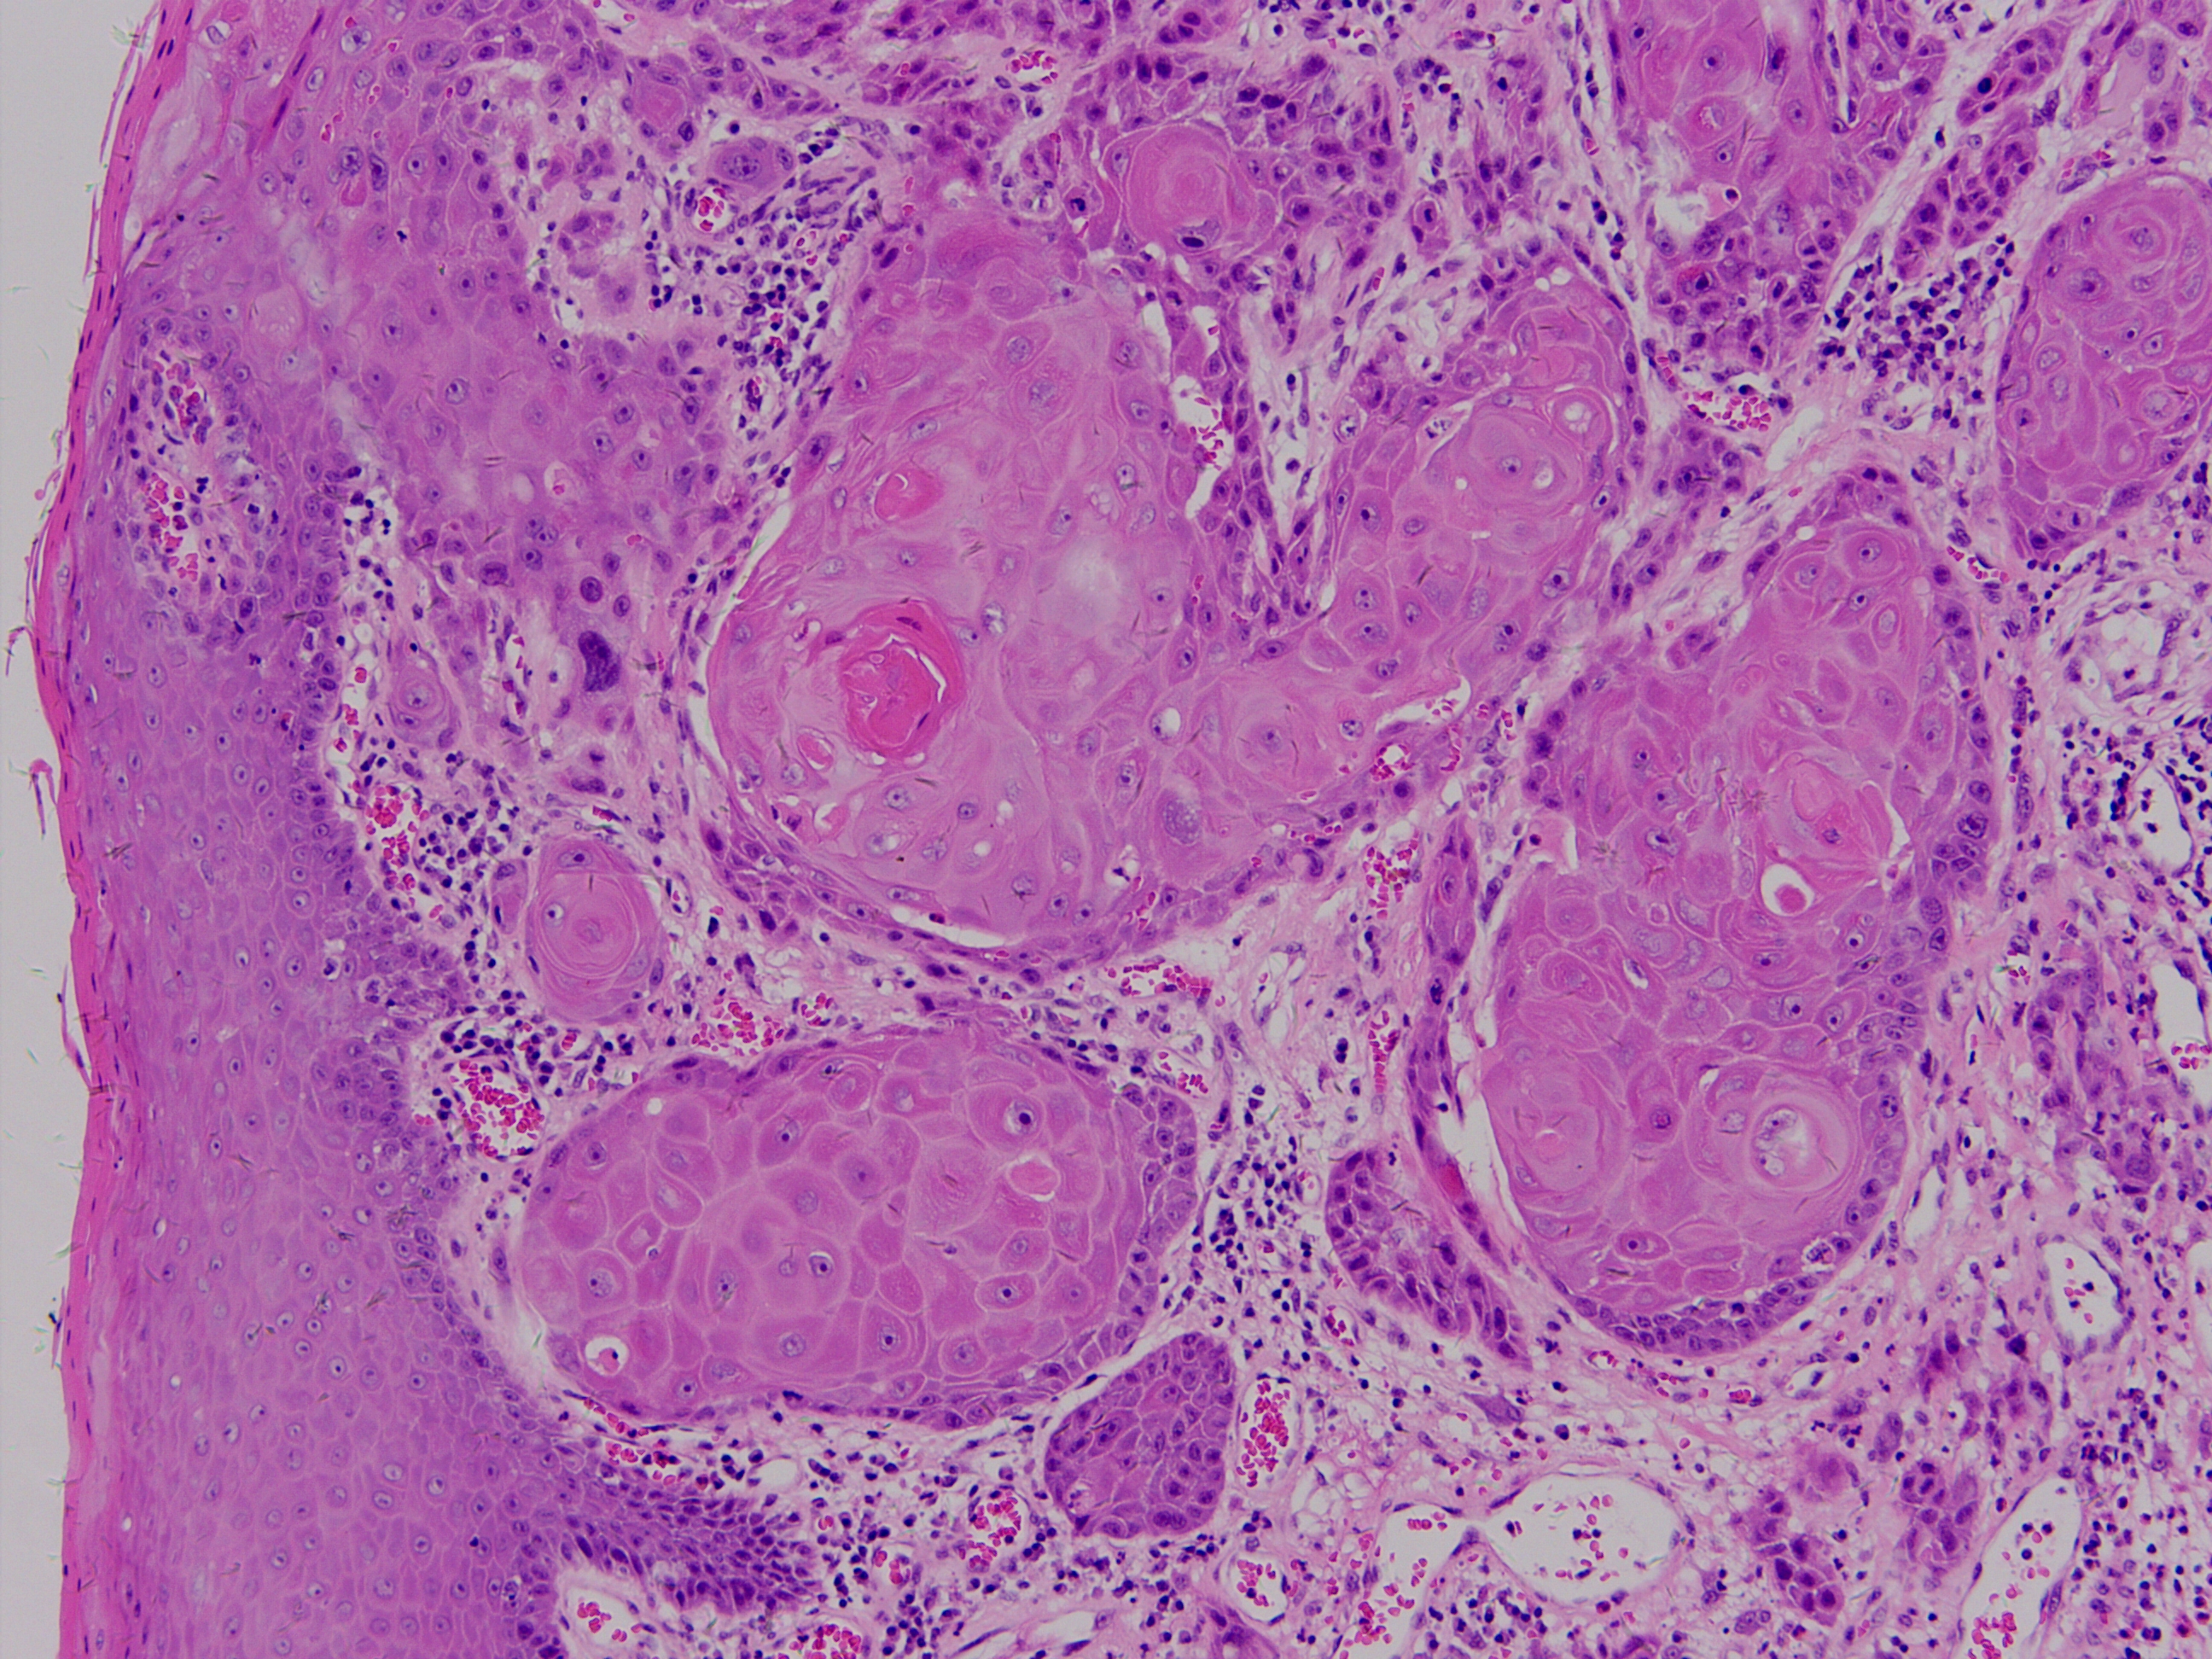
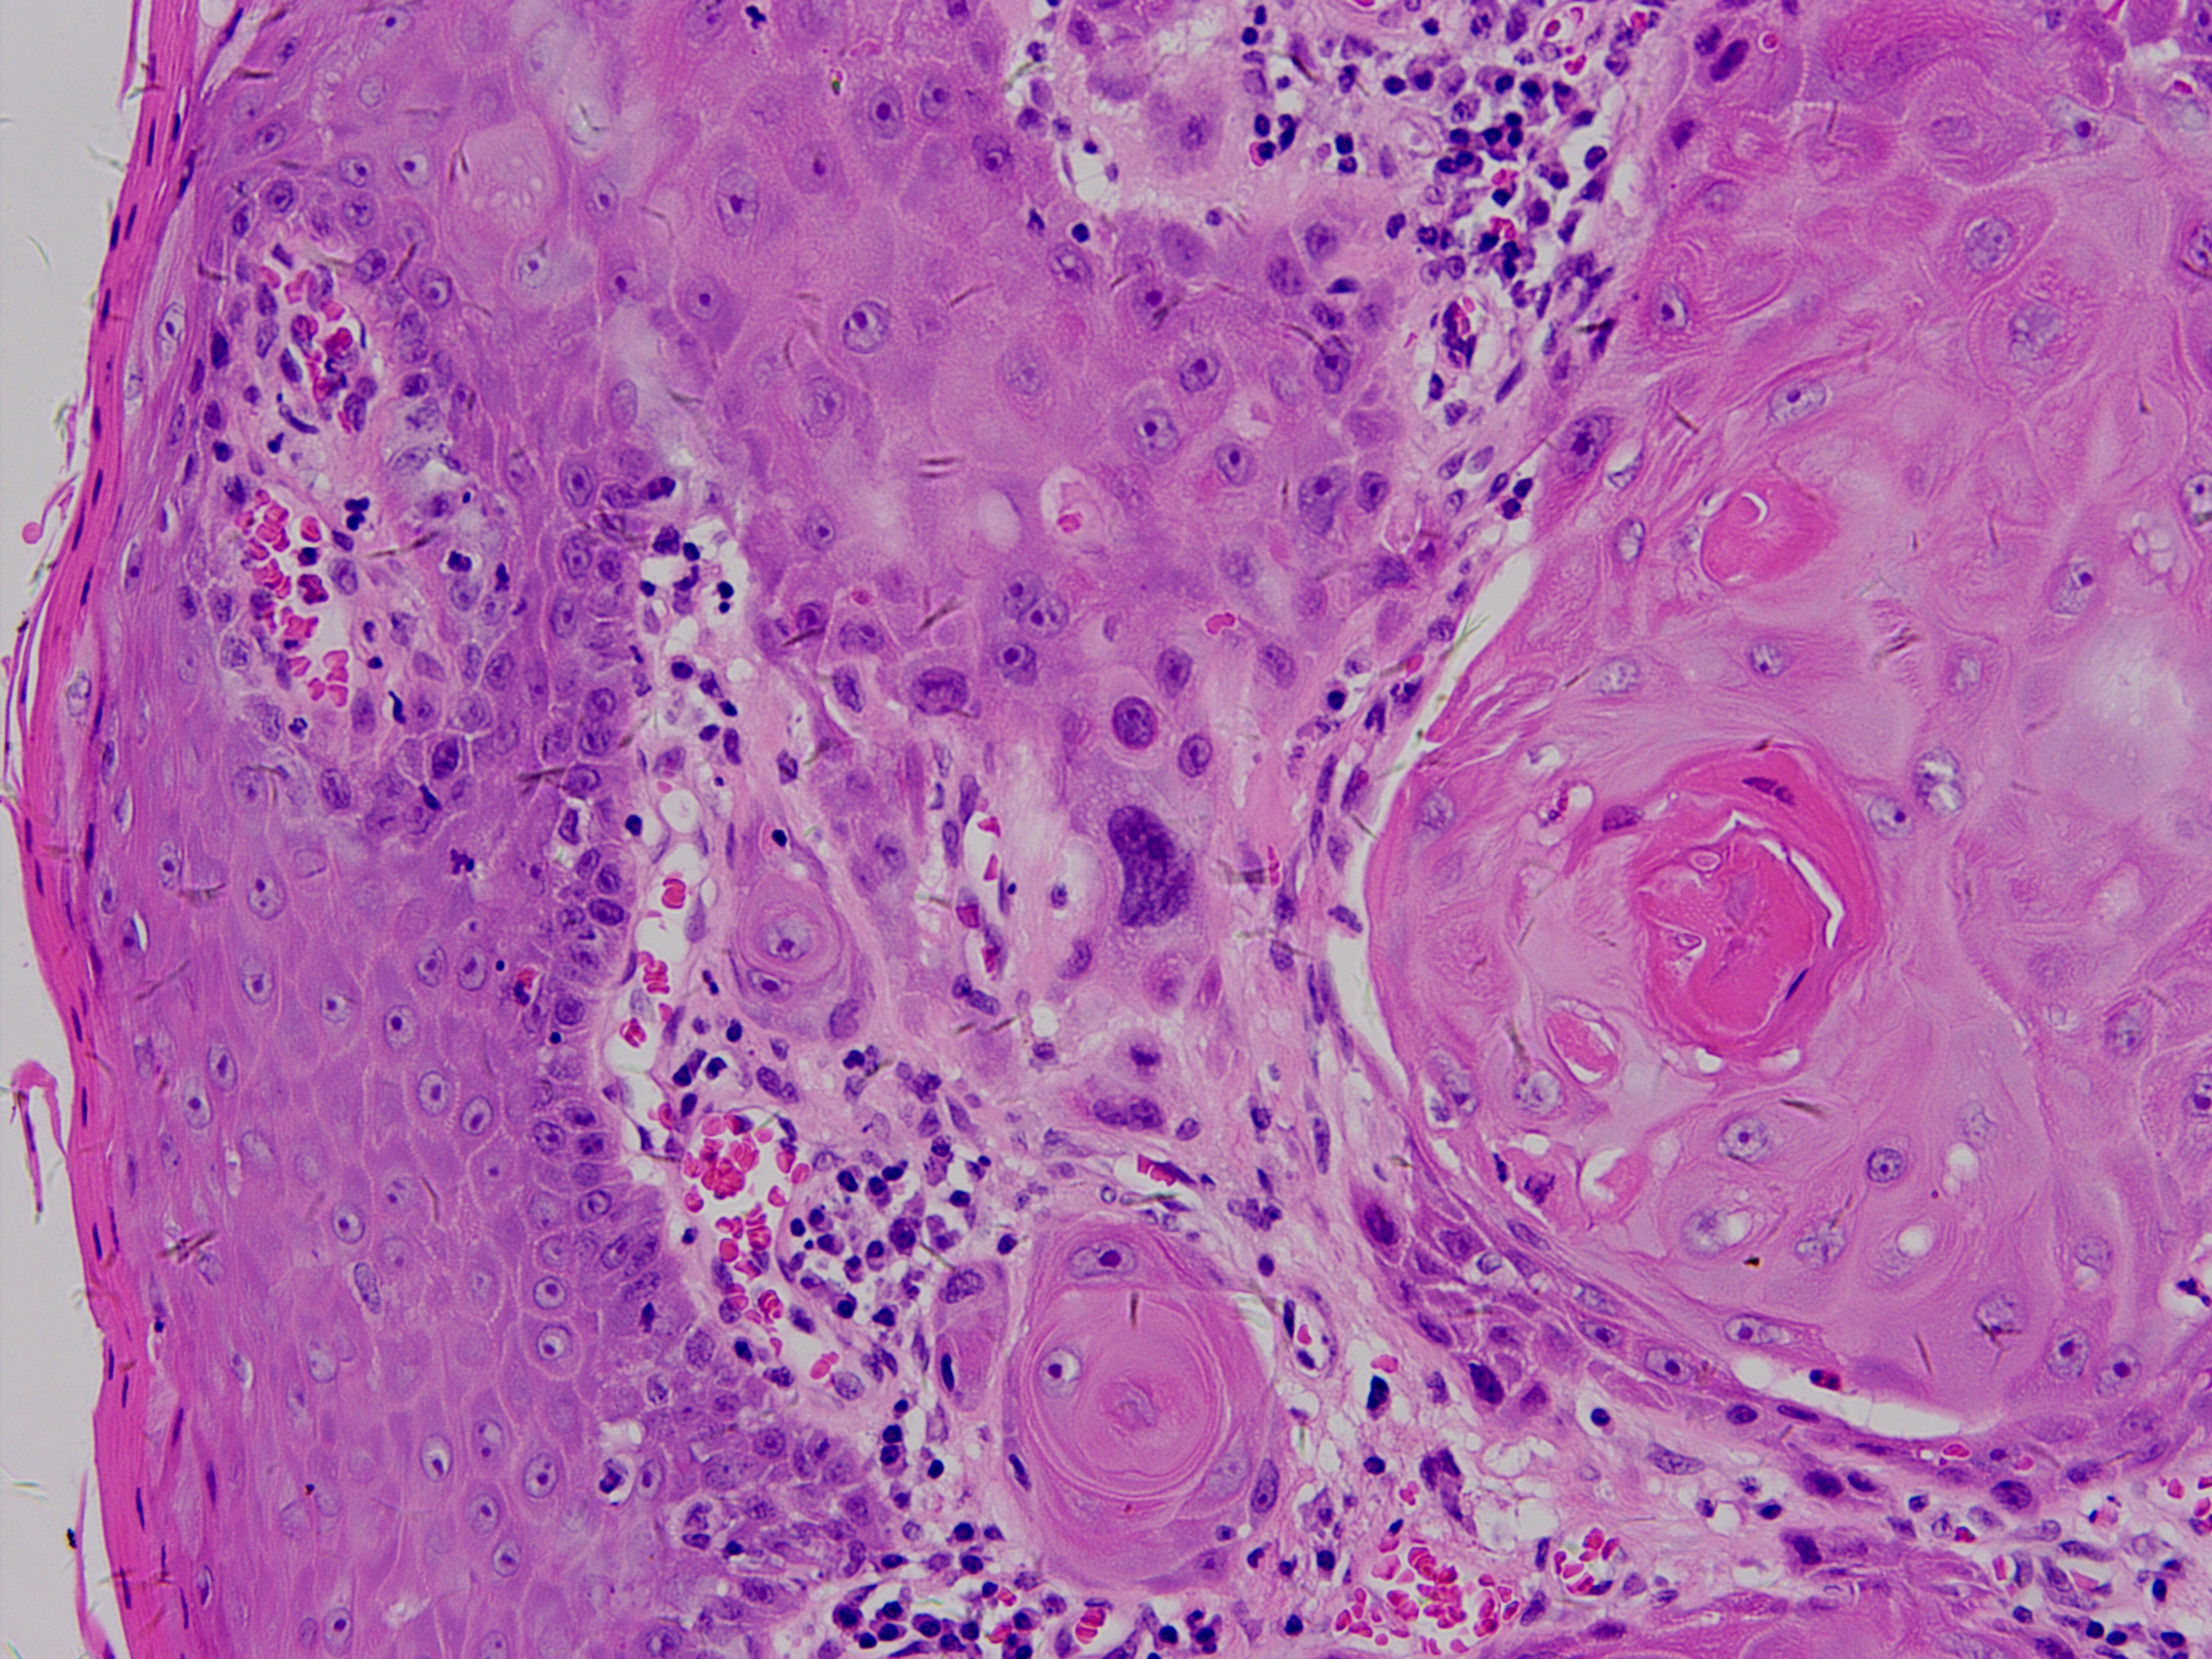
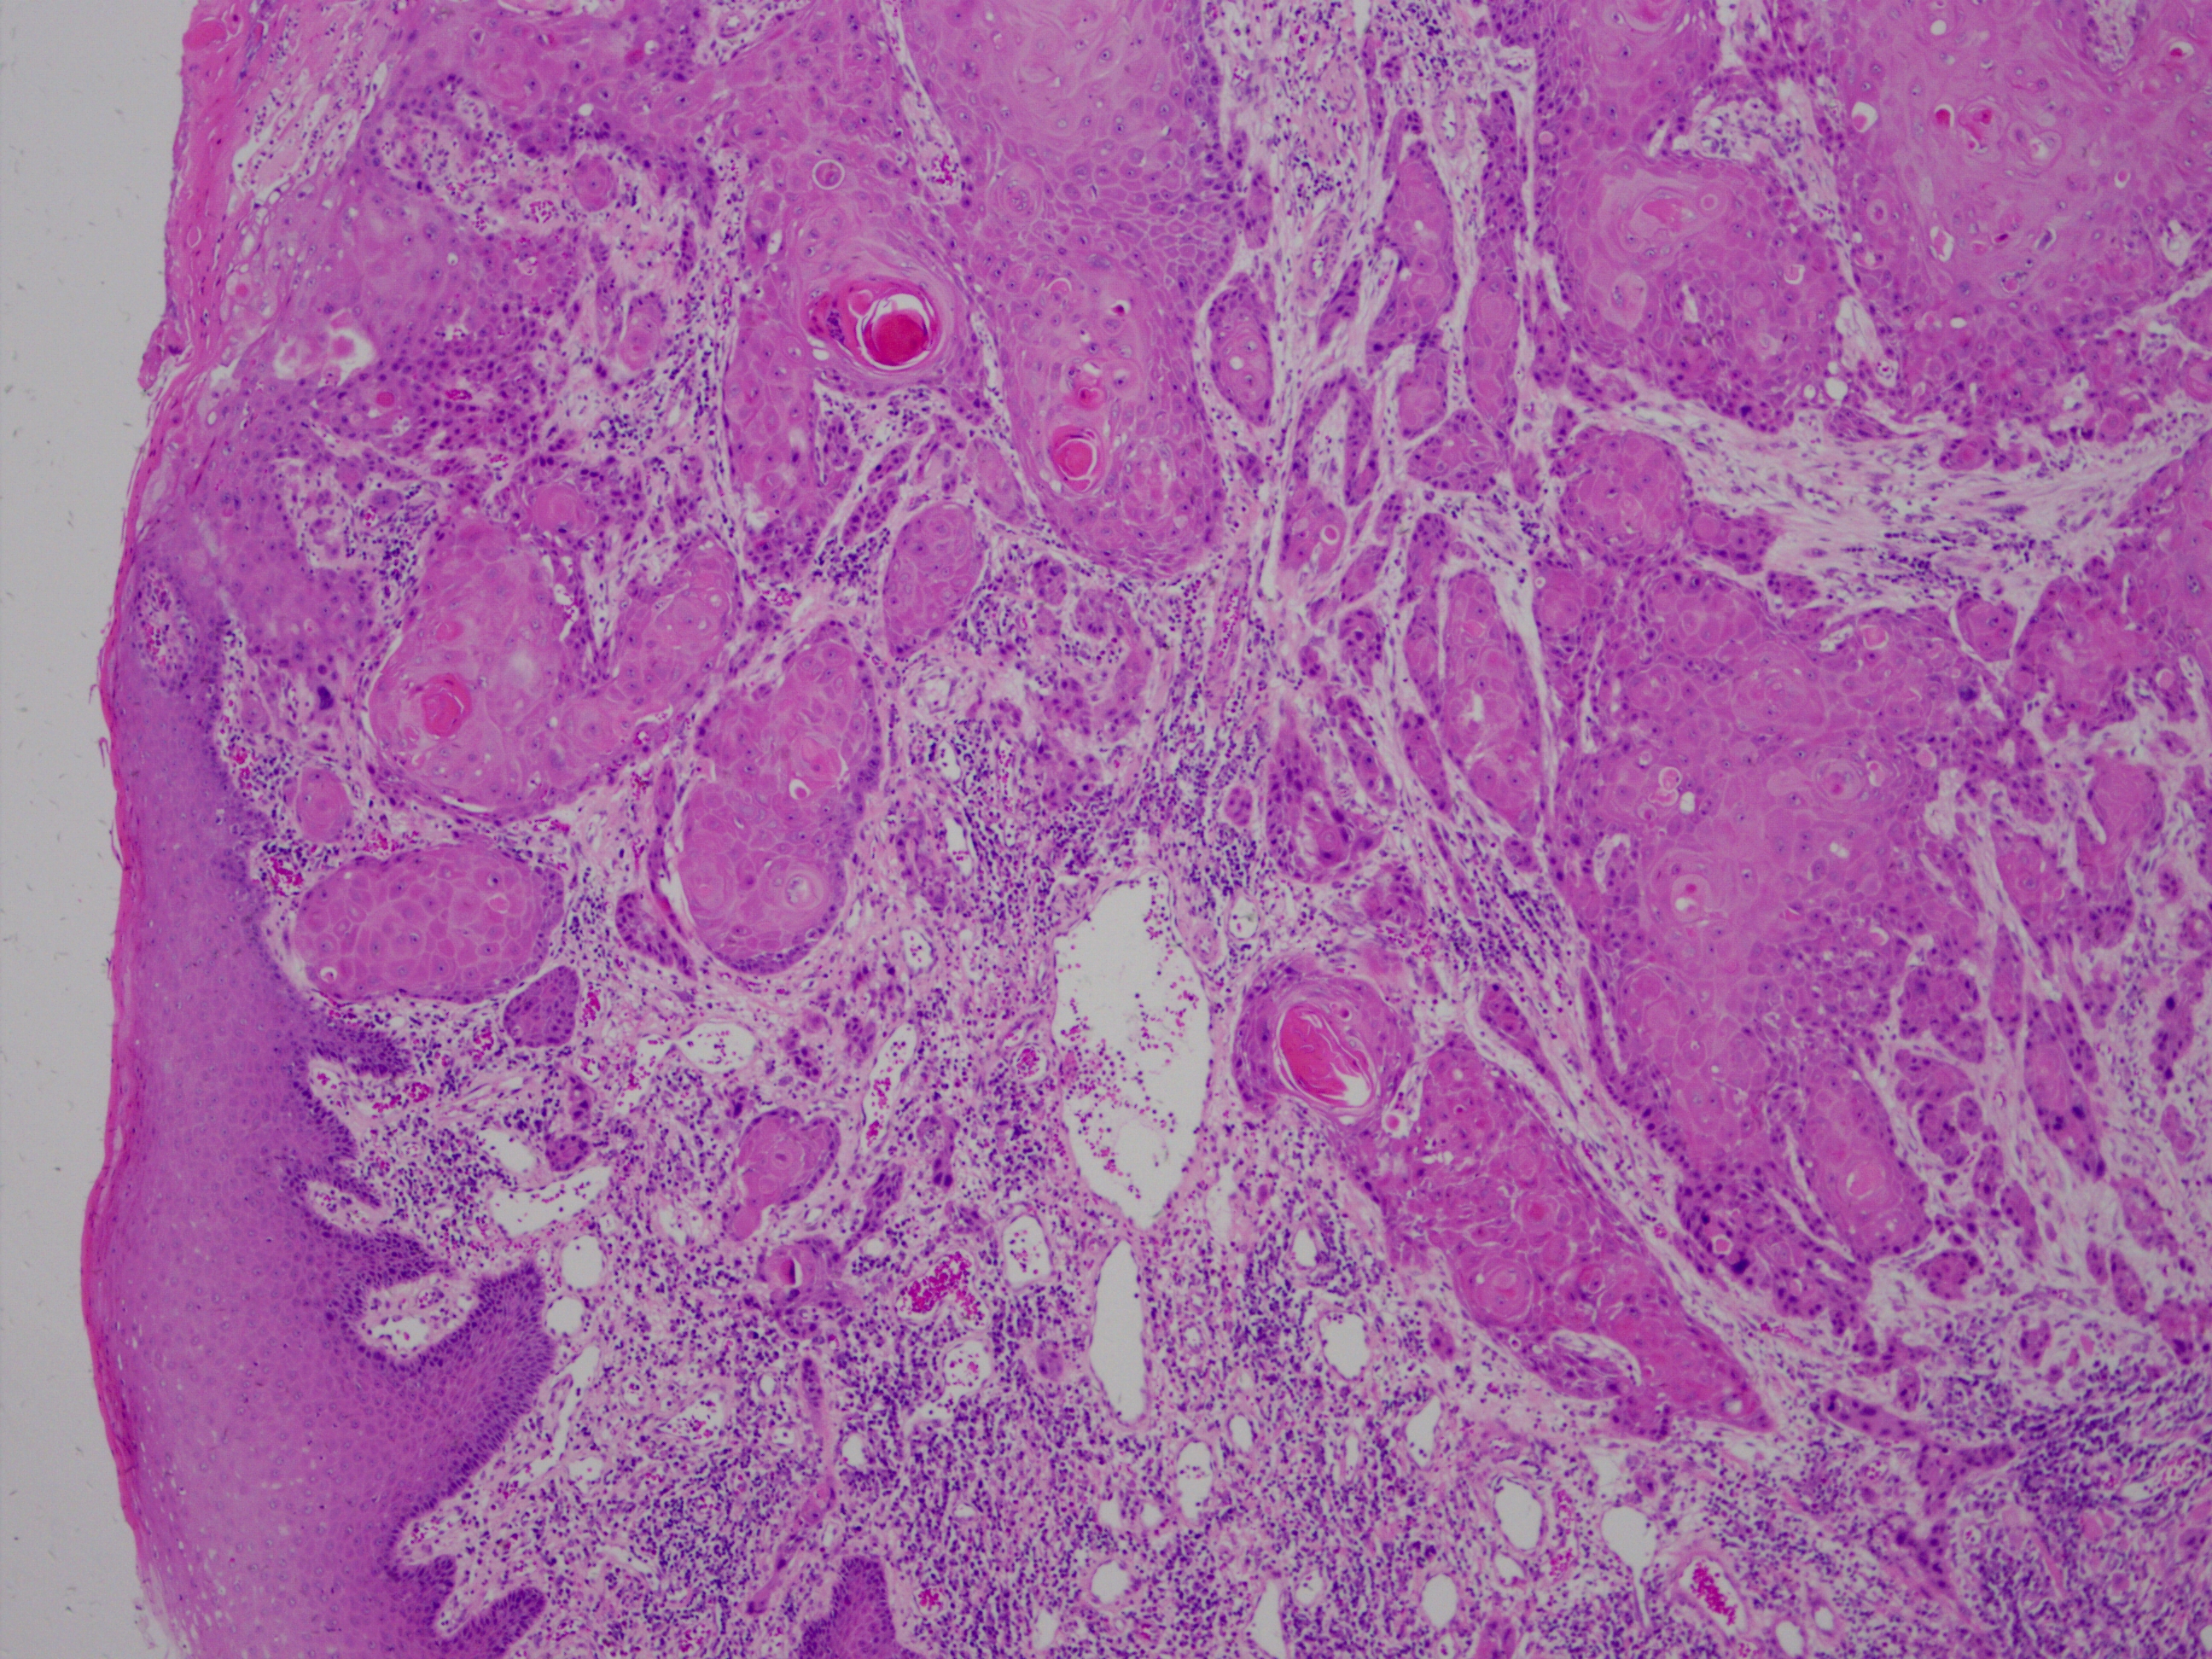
Paraffin section from the tongue, H&E: three views of one area from the tumor at ×100, ×200 and ×40, in that order.
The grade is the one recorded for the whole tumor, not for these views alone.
The recorded diagnosis is well differentiated oral squamous cell carcinoma.